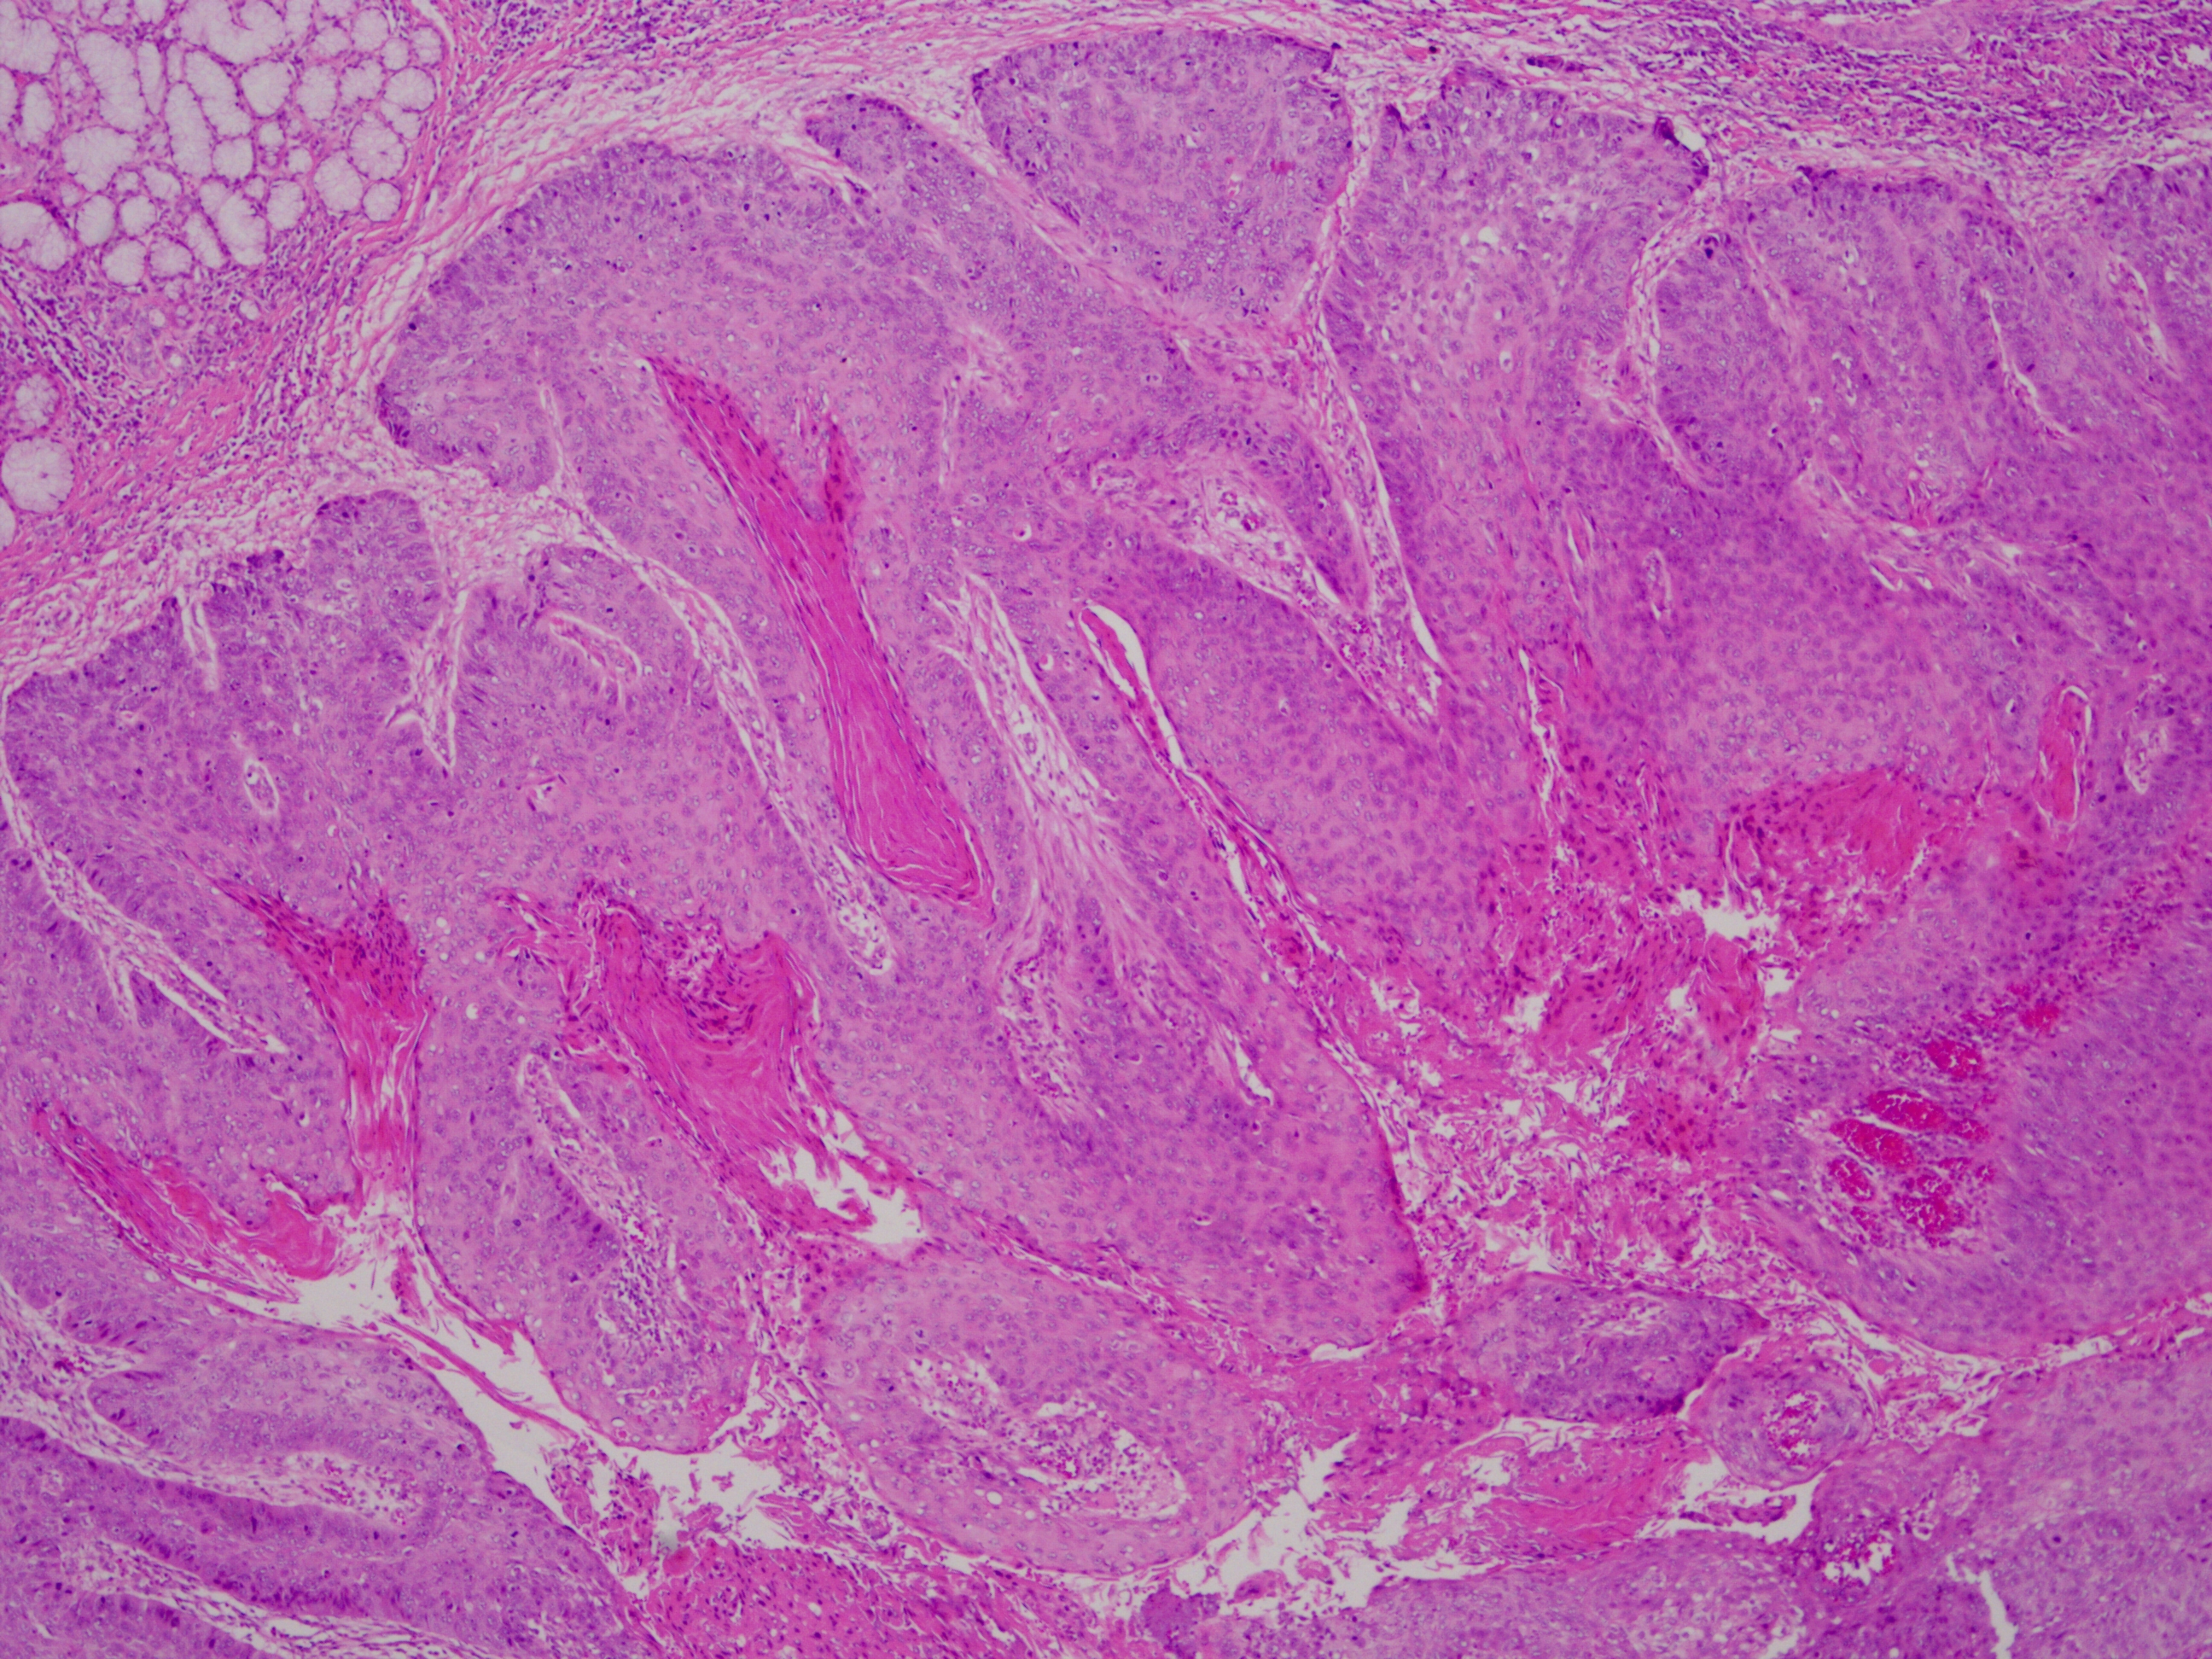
Image 1: H&E stain, original magnification x40.
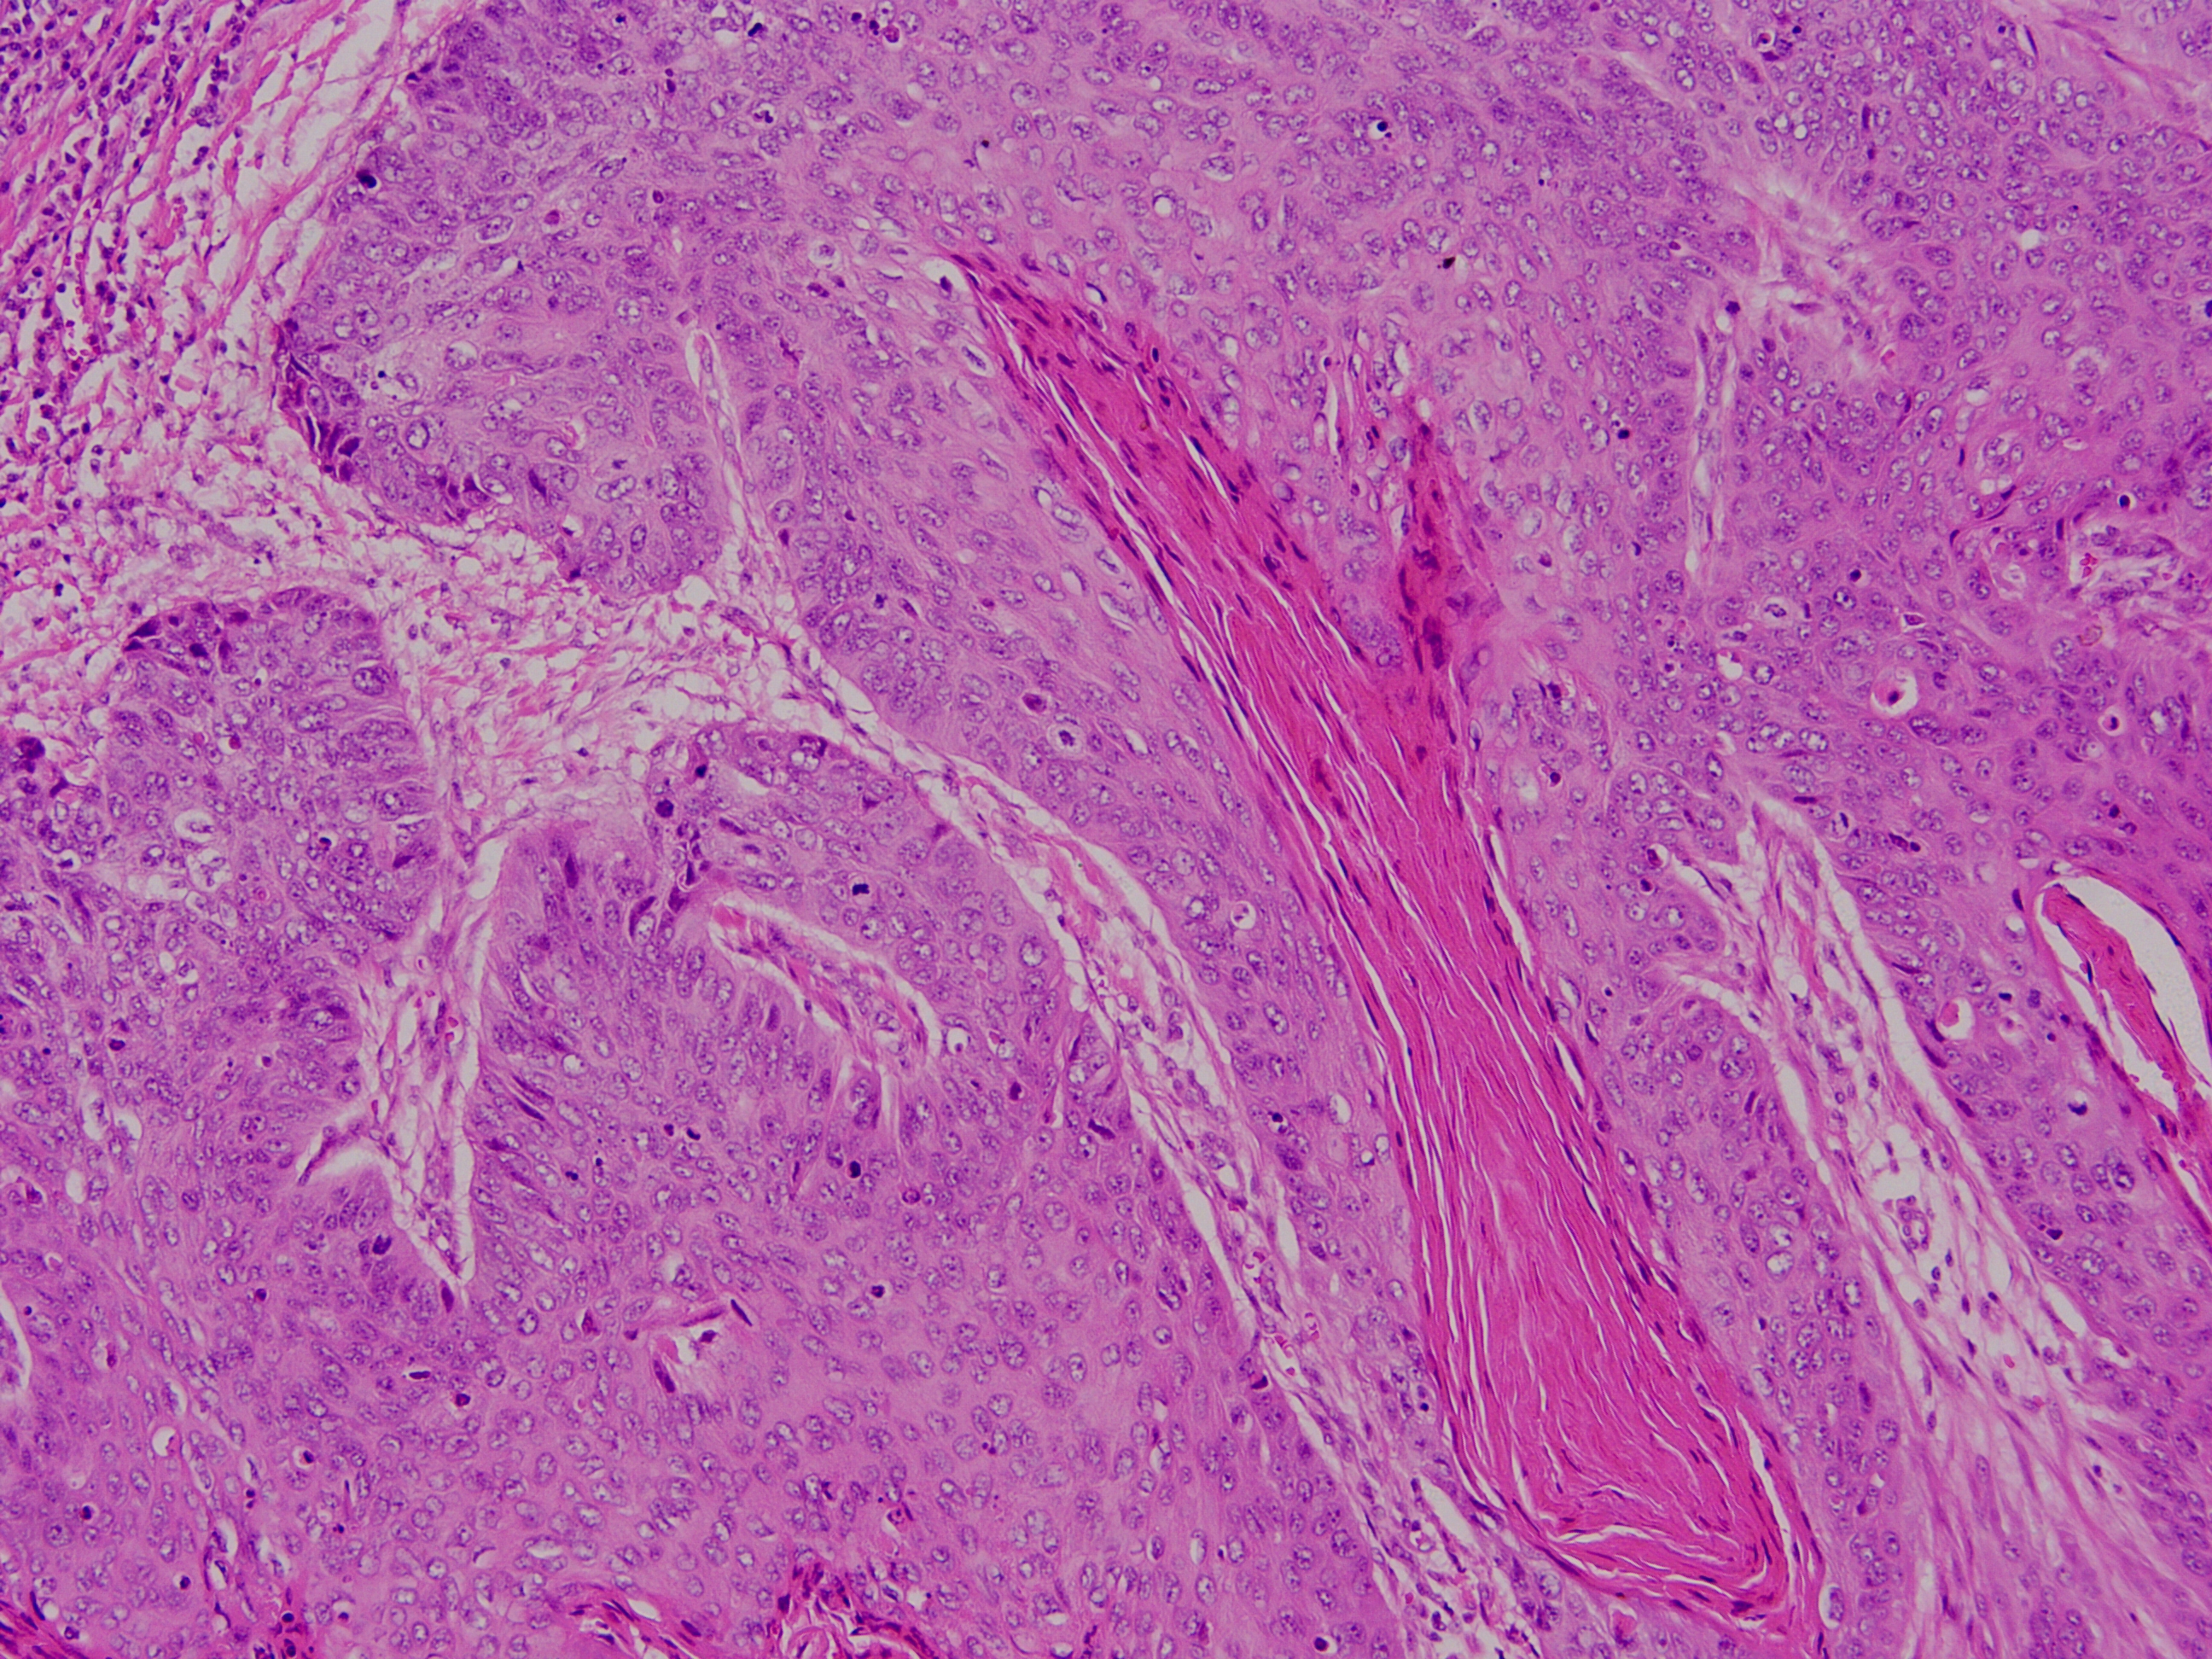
Image 2: H&E stain, original magnification x100.
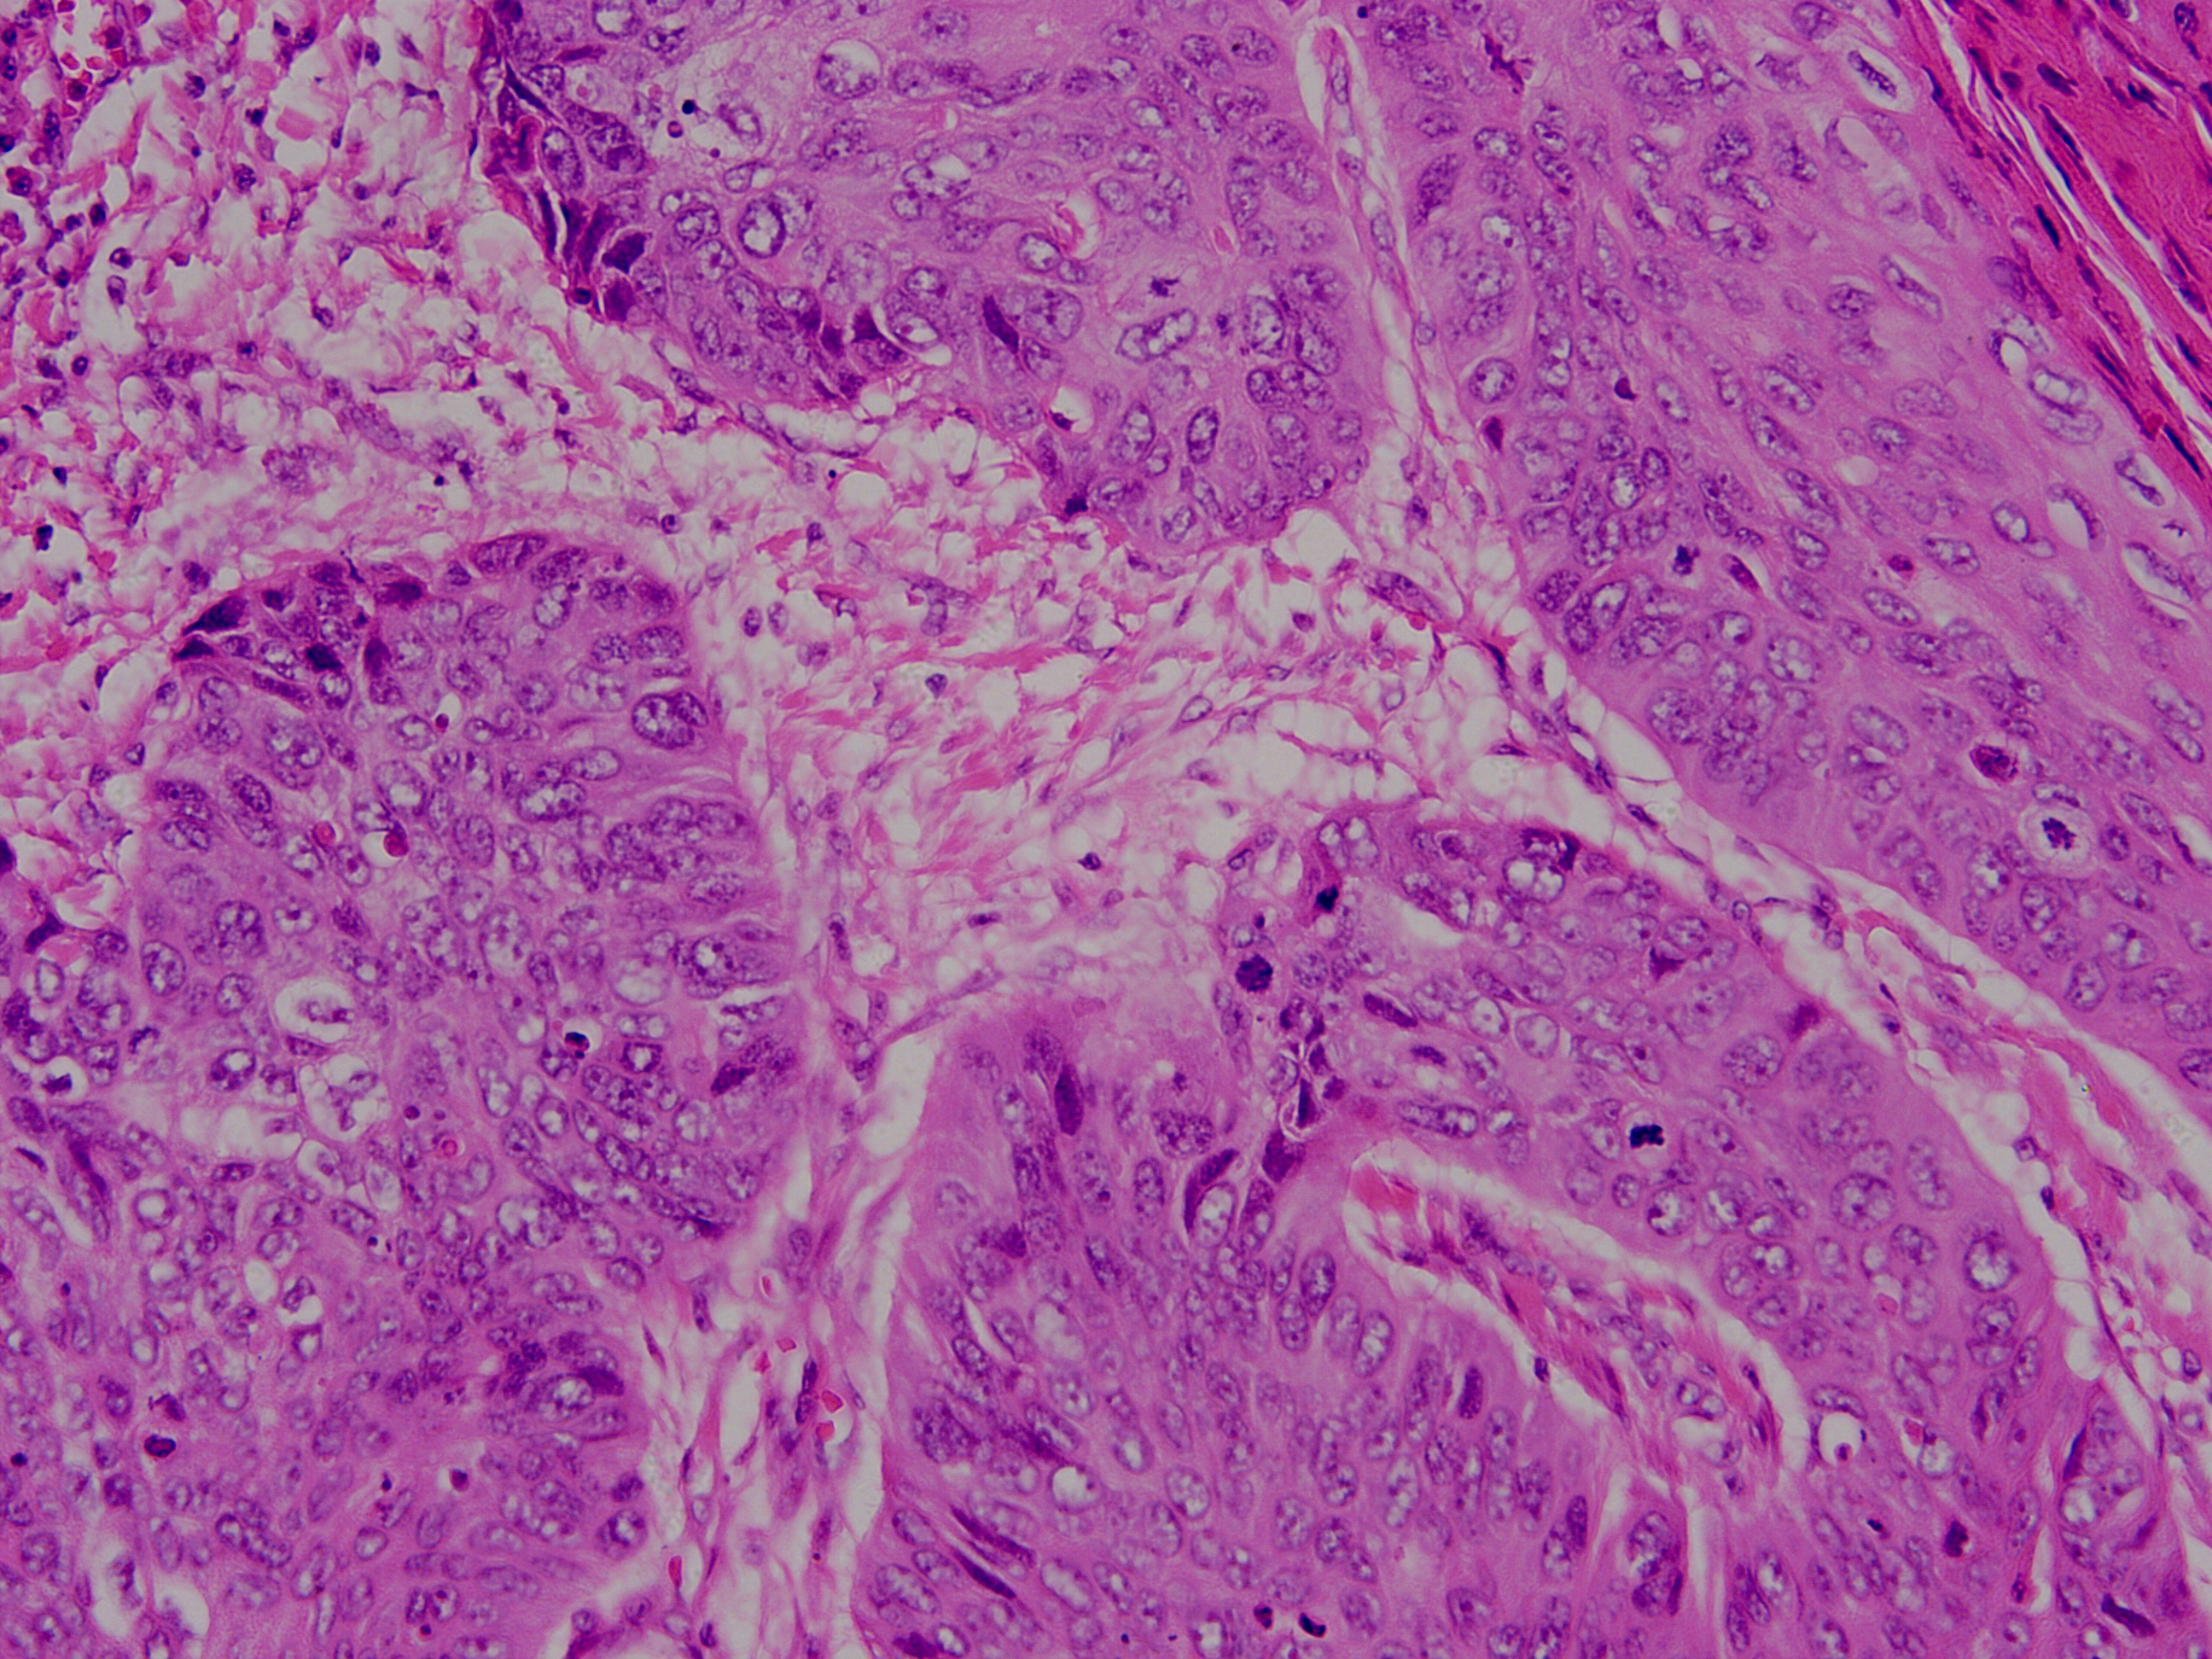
Image 3: H&E stain, original magnification x200.
Three microscope photos: a lesion removed from the oropharynx or palate, stained with H&E, showing the tumor core.
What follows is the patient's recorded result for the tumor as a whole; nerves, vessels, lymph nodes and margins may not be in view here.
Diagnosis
Squamous cell carcinoma, moderately differentiated.
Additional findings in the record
The record does not list vascular invasion, perineural invasion or metastasis to head and neck lymph nodes. The record gives the resection margin as clear of tumor.